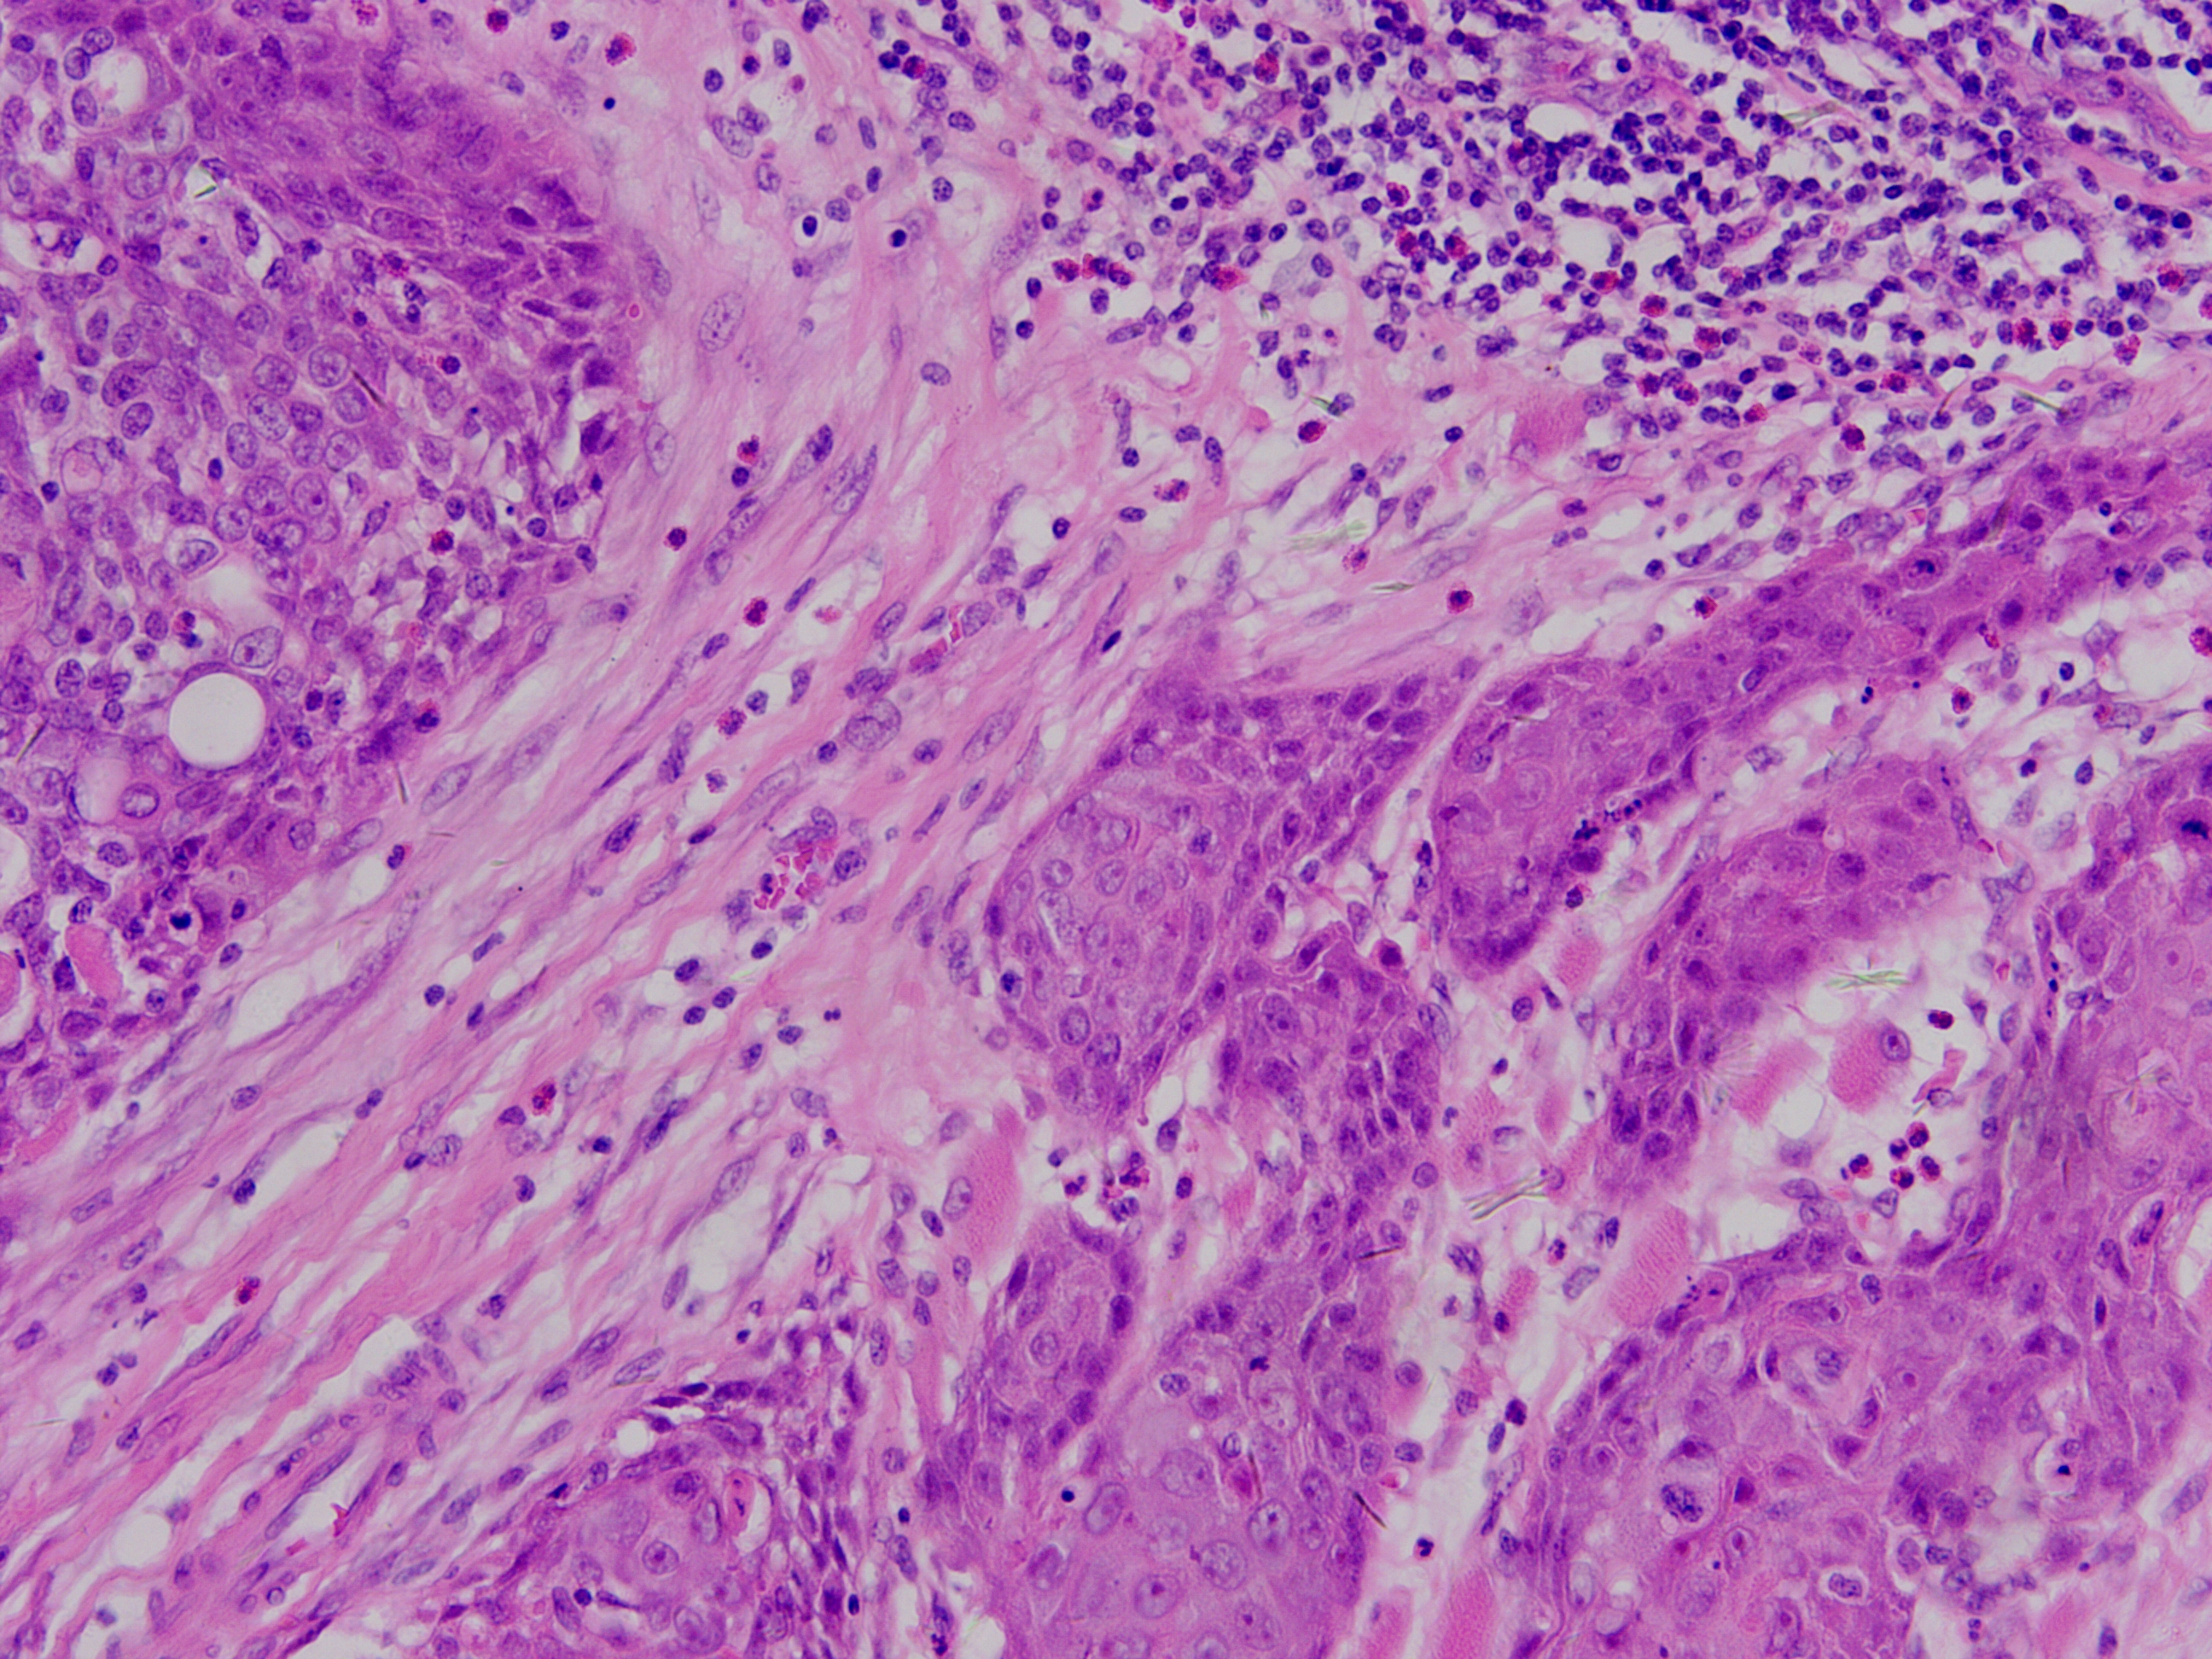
View 1: original magnification ×200.
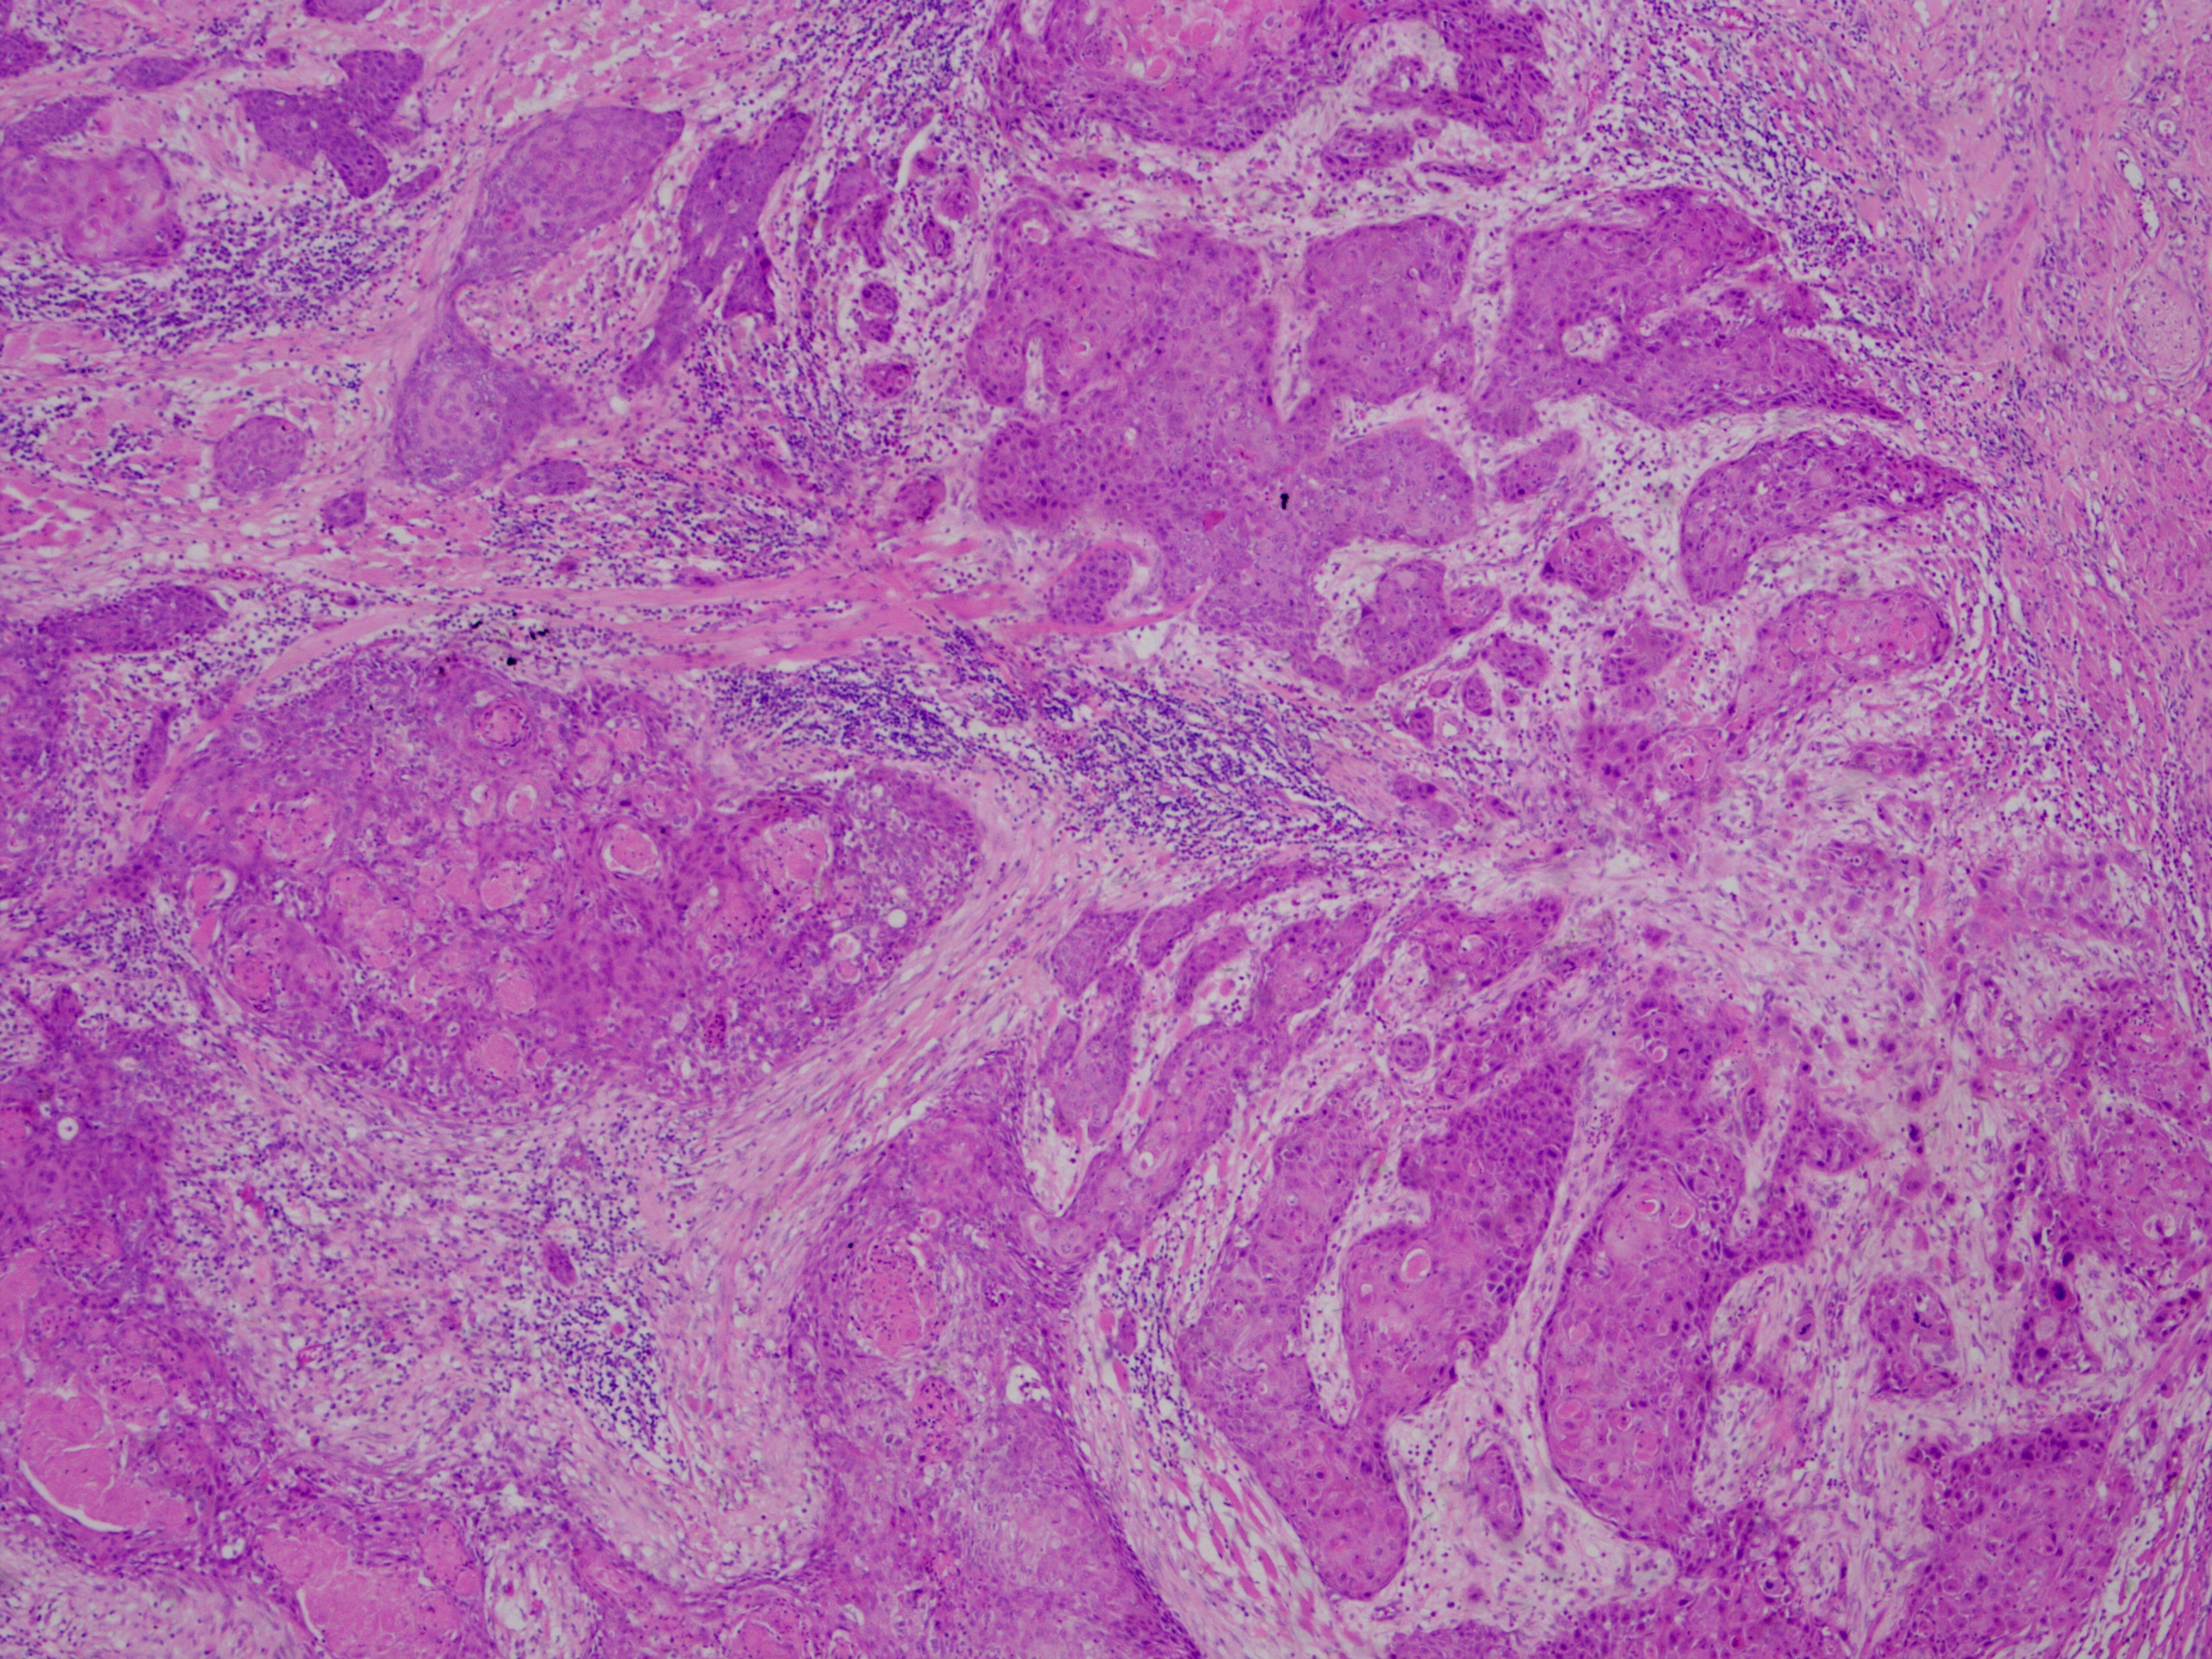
View 2: original magnification ×40.
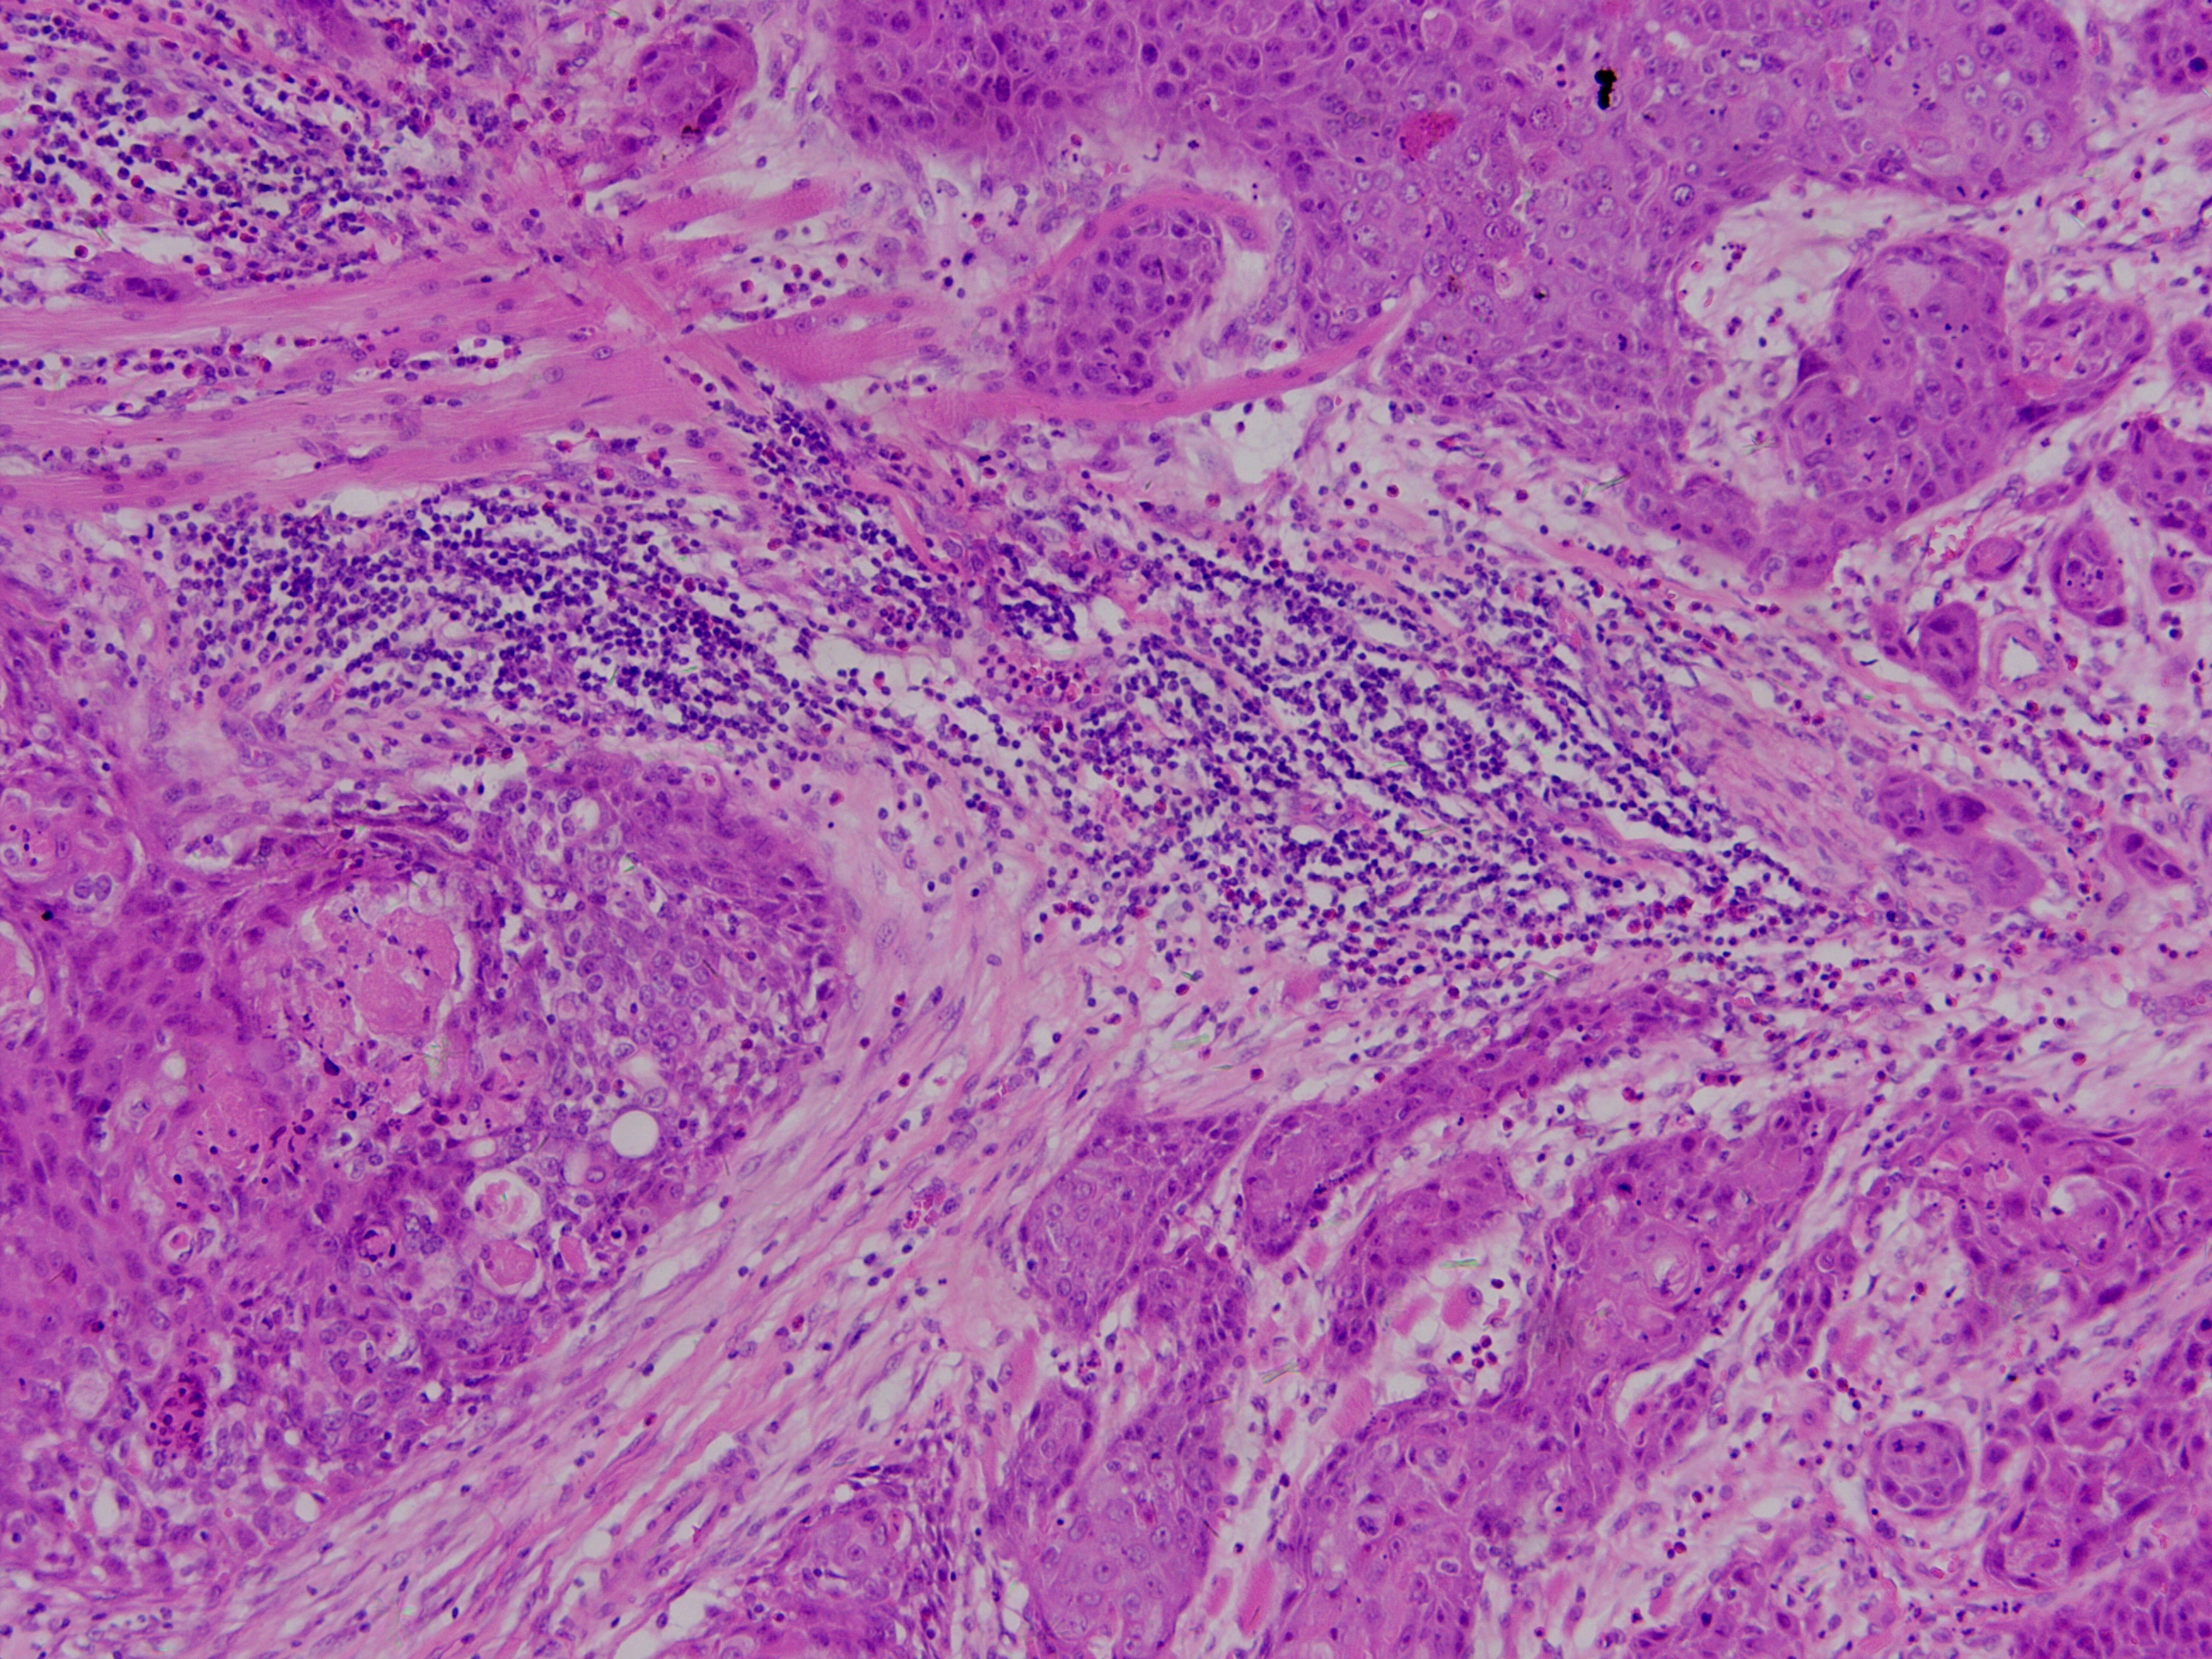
View 3: original magnification ×100.
Paraffin section from the tongue, H&E: three views of one area from the central part of the tumor.
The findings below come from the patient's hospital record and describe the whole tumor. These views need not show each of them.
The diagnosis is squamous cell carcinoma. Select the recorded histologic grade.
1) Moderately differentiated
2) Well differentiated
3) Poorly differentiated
Answer: 1) Moderately differentiated.
The patient's record lists metastasis to head and neck lymph nodes. There is no record of perineural invasion or vascular invasion. The surgical margin was clear of tumor.